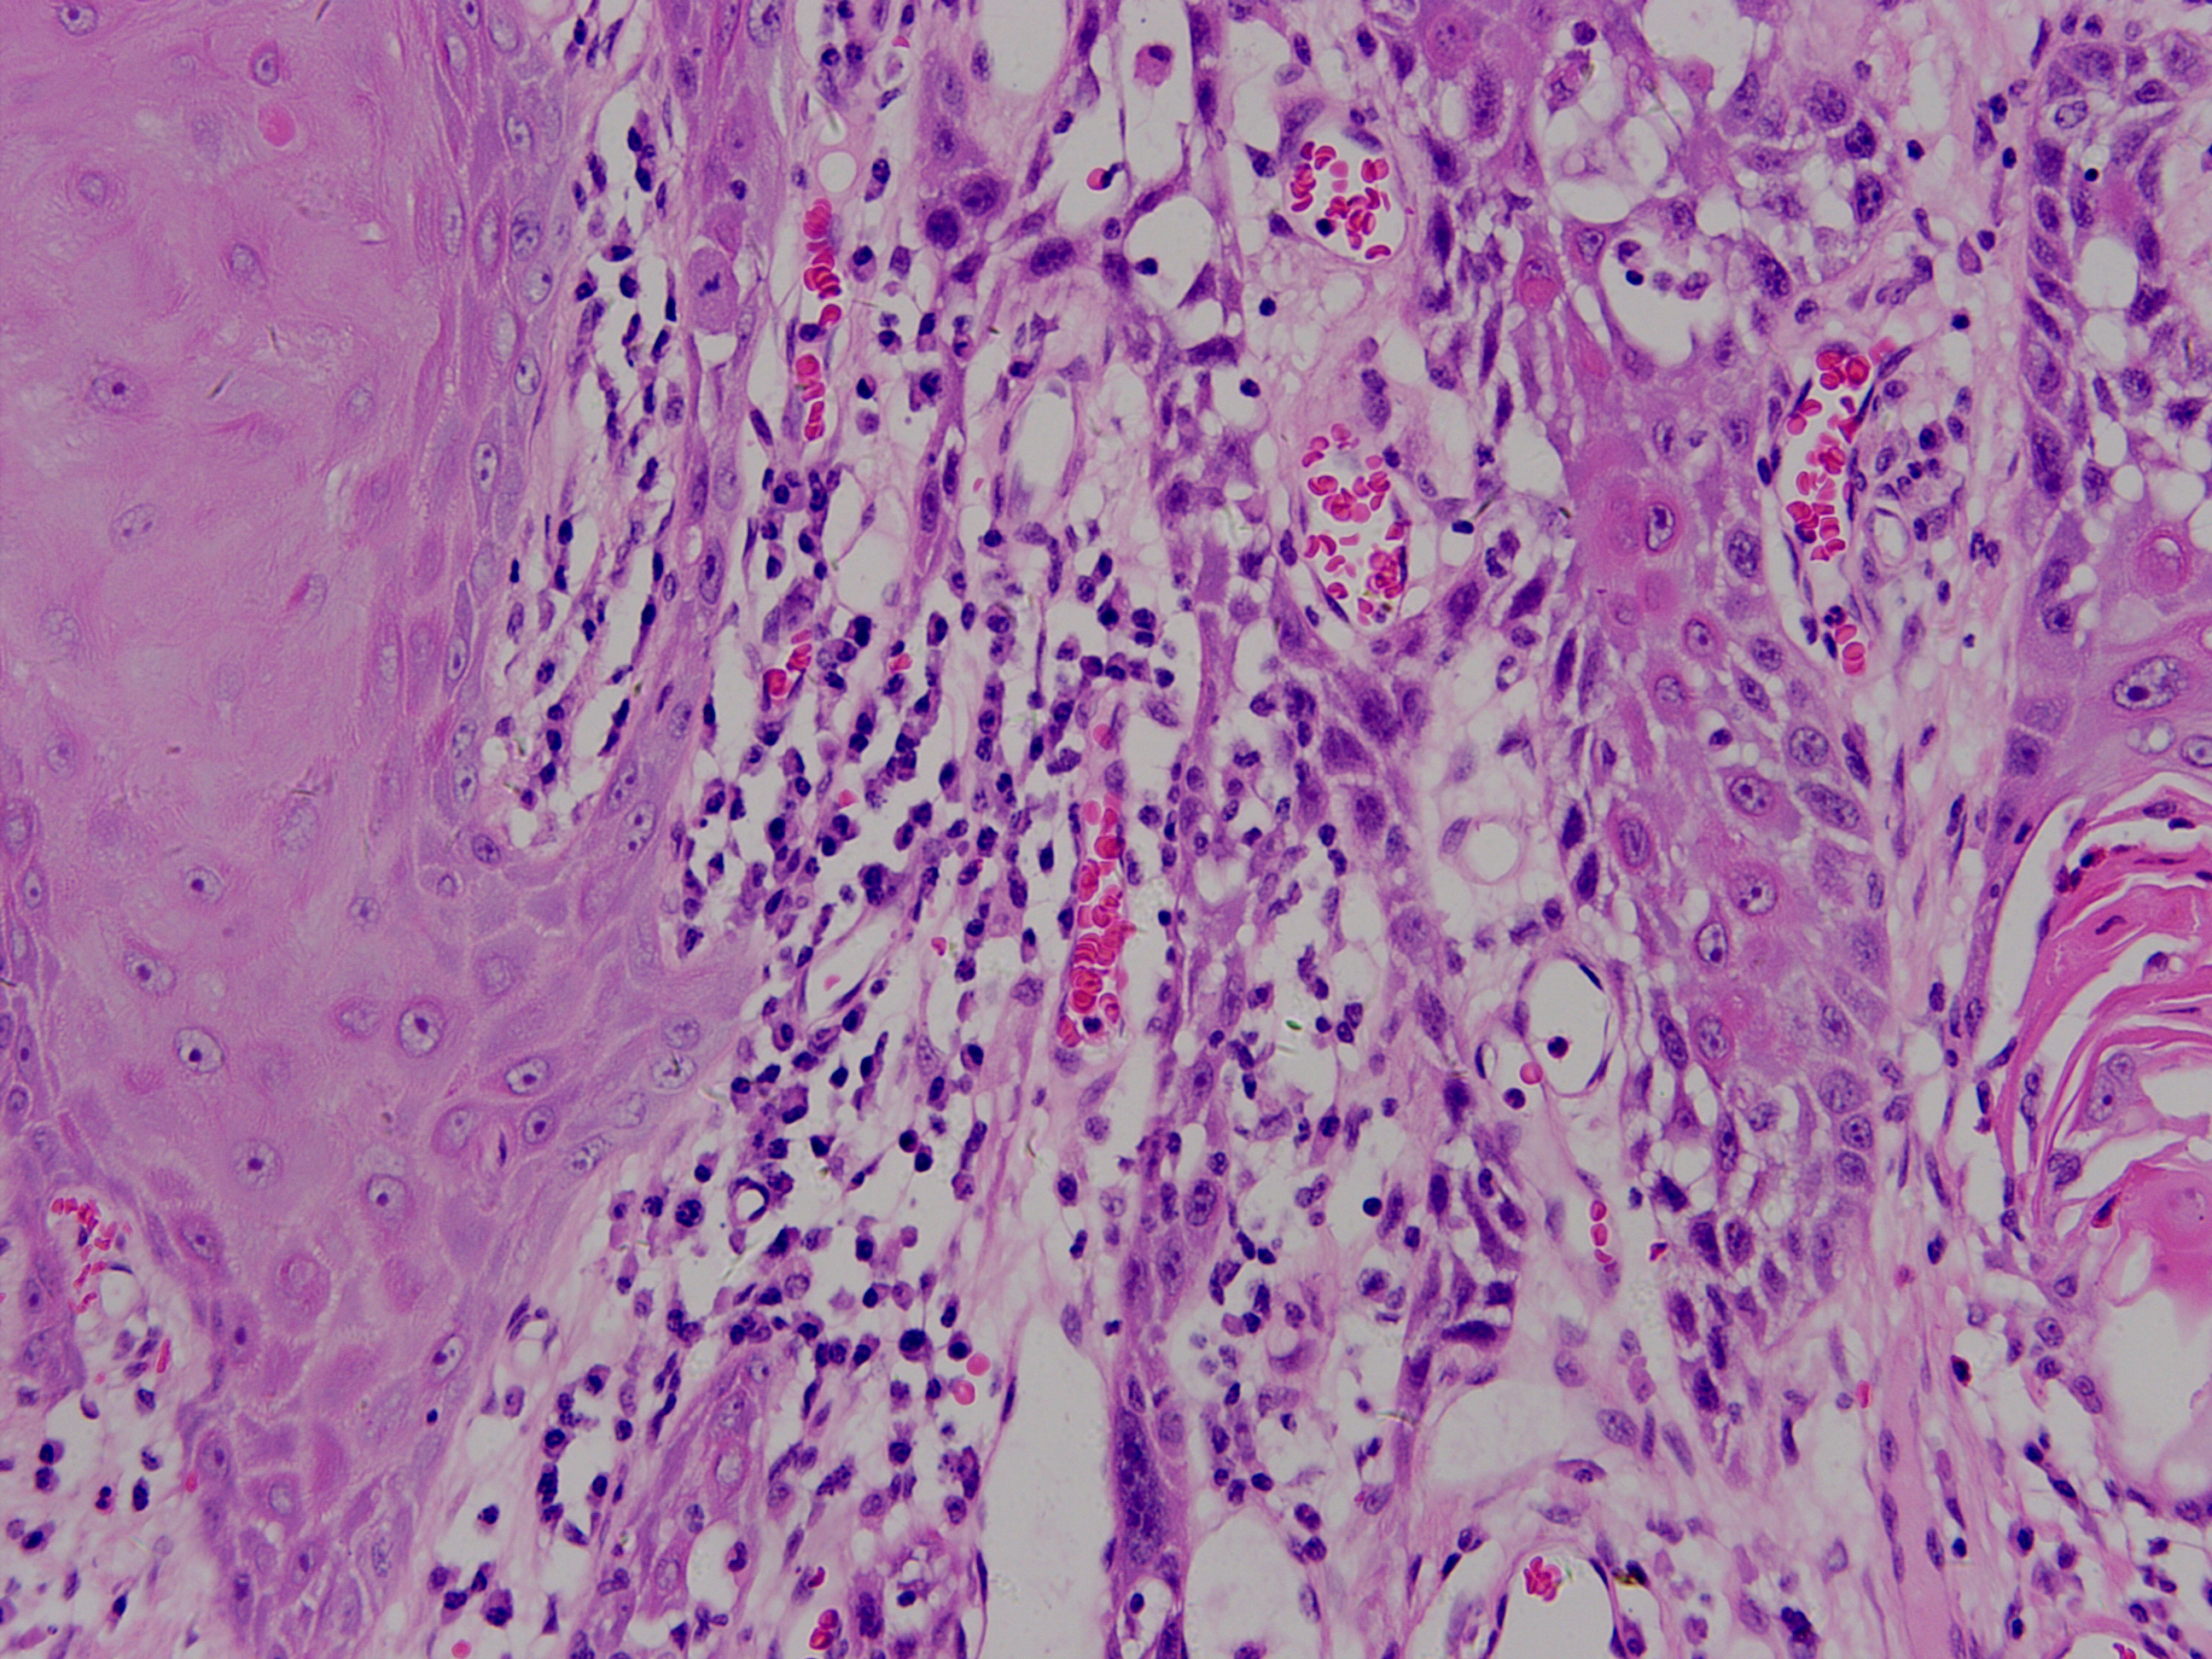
View 1: total magnification 200×.
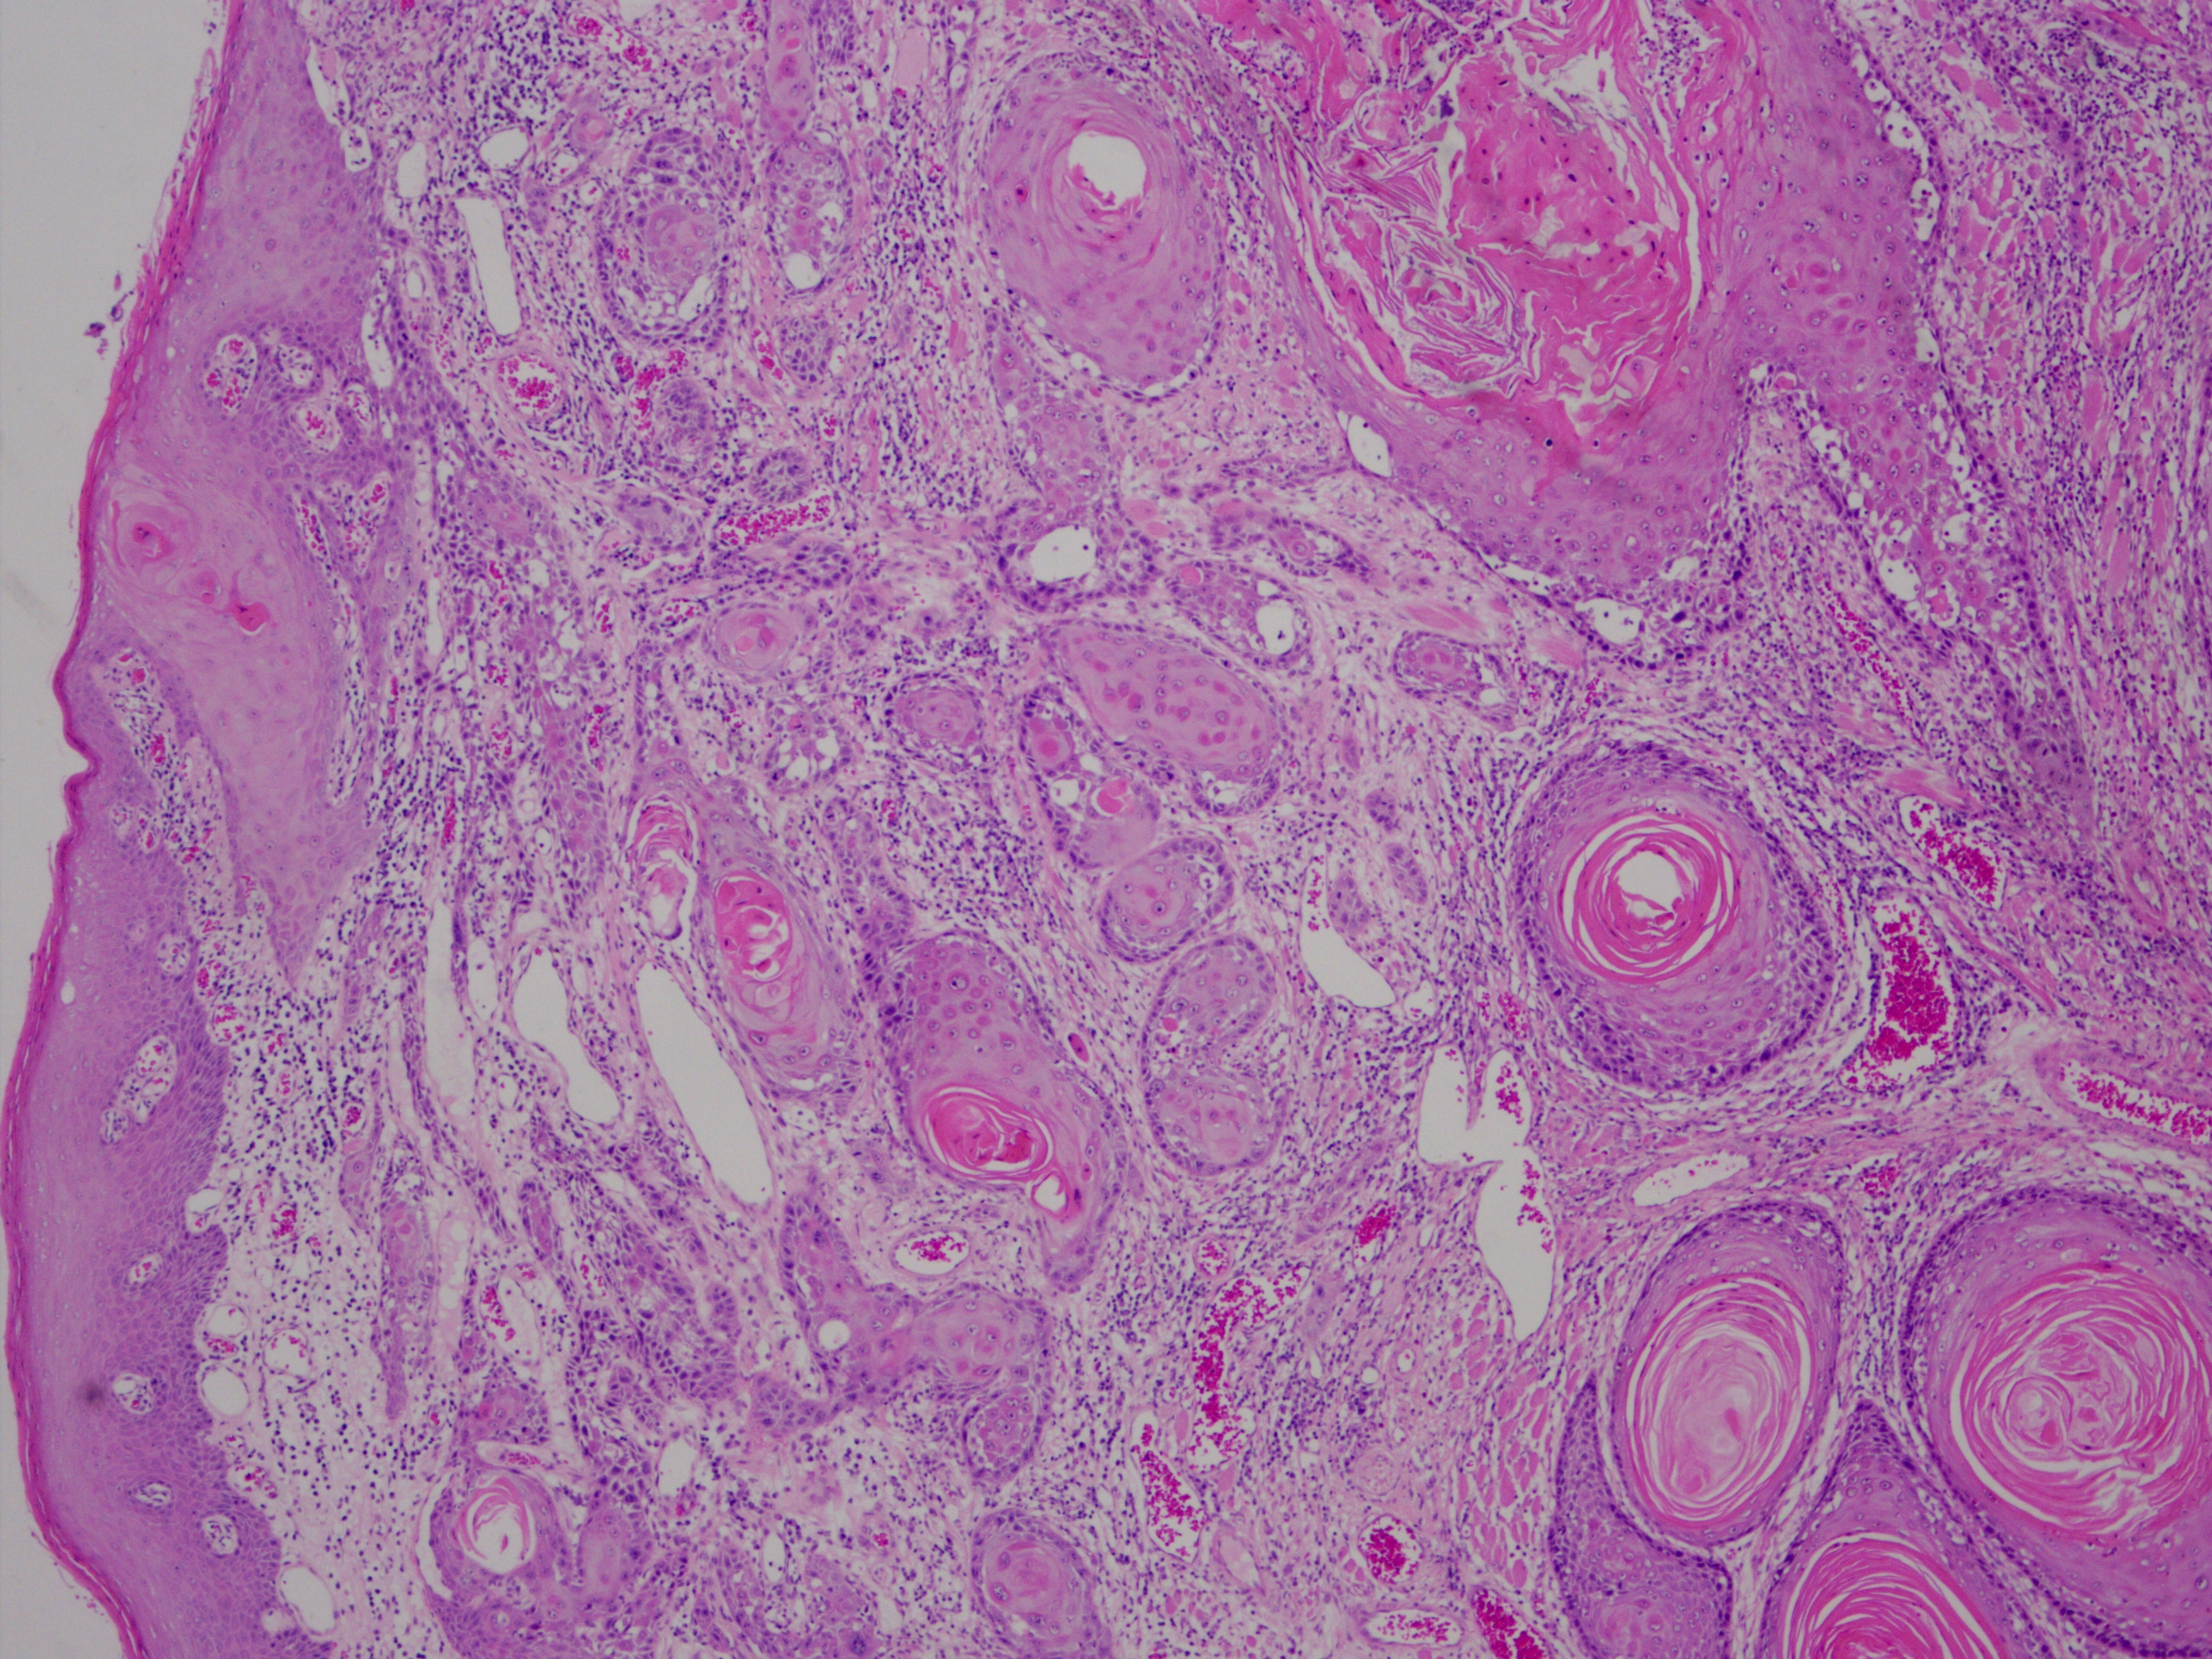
View 2: total magnification 40×.
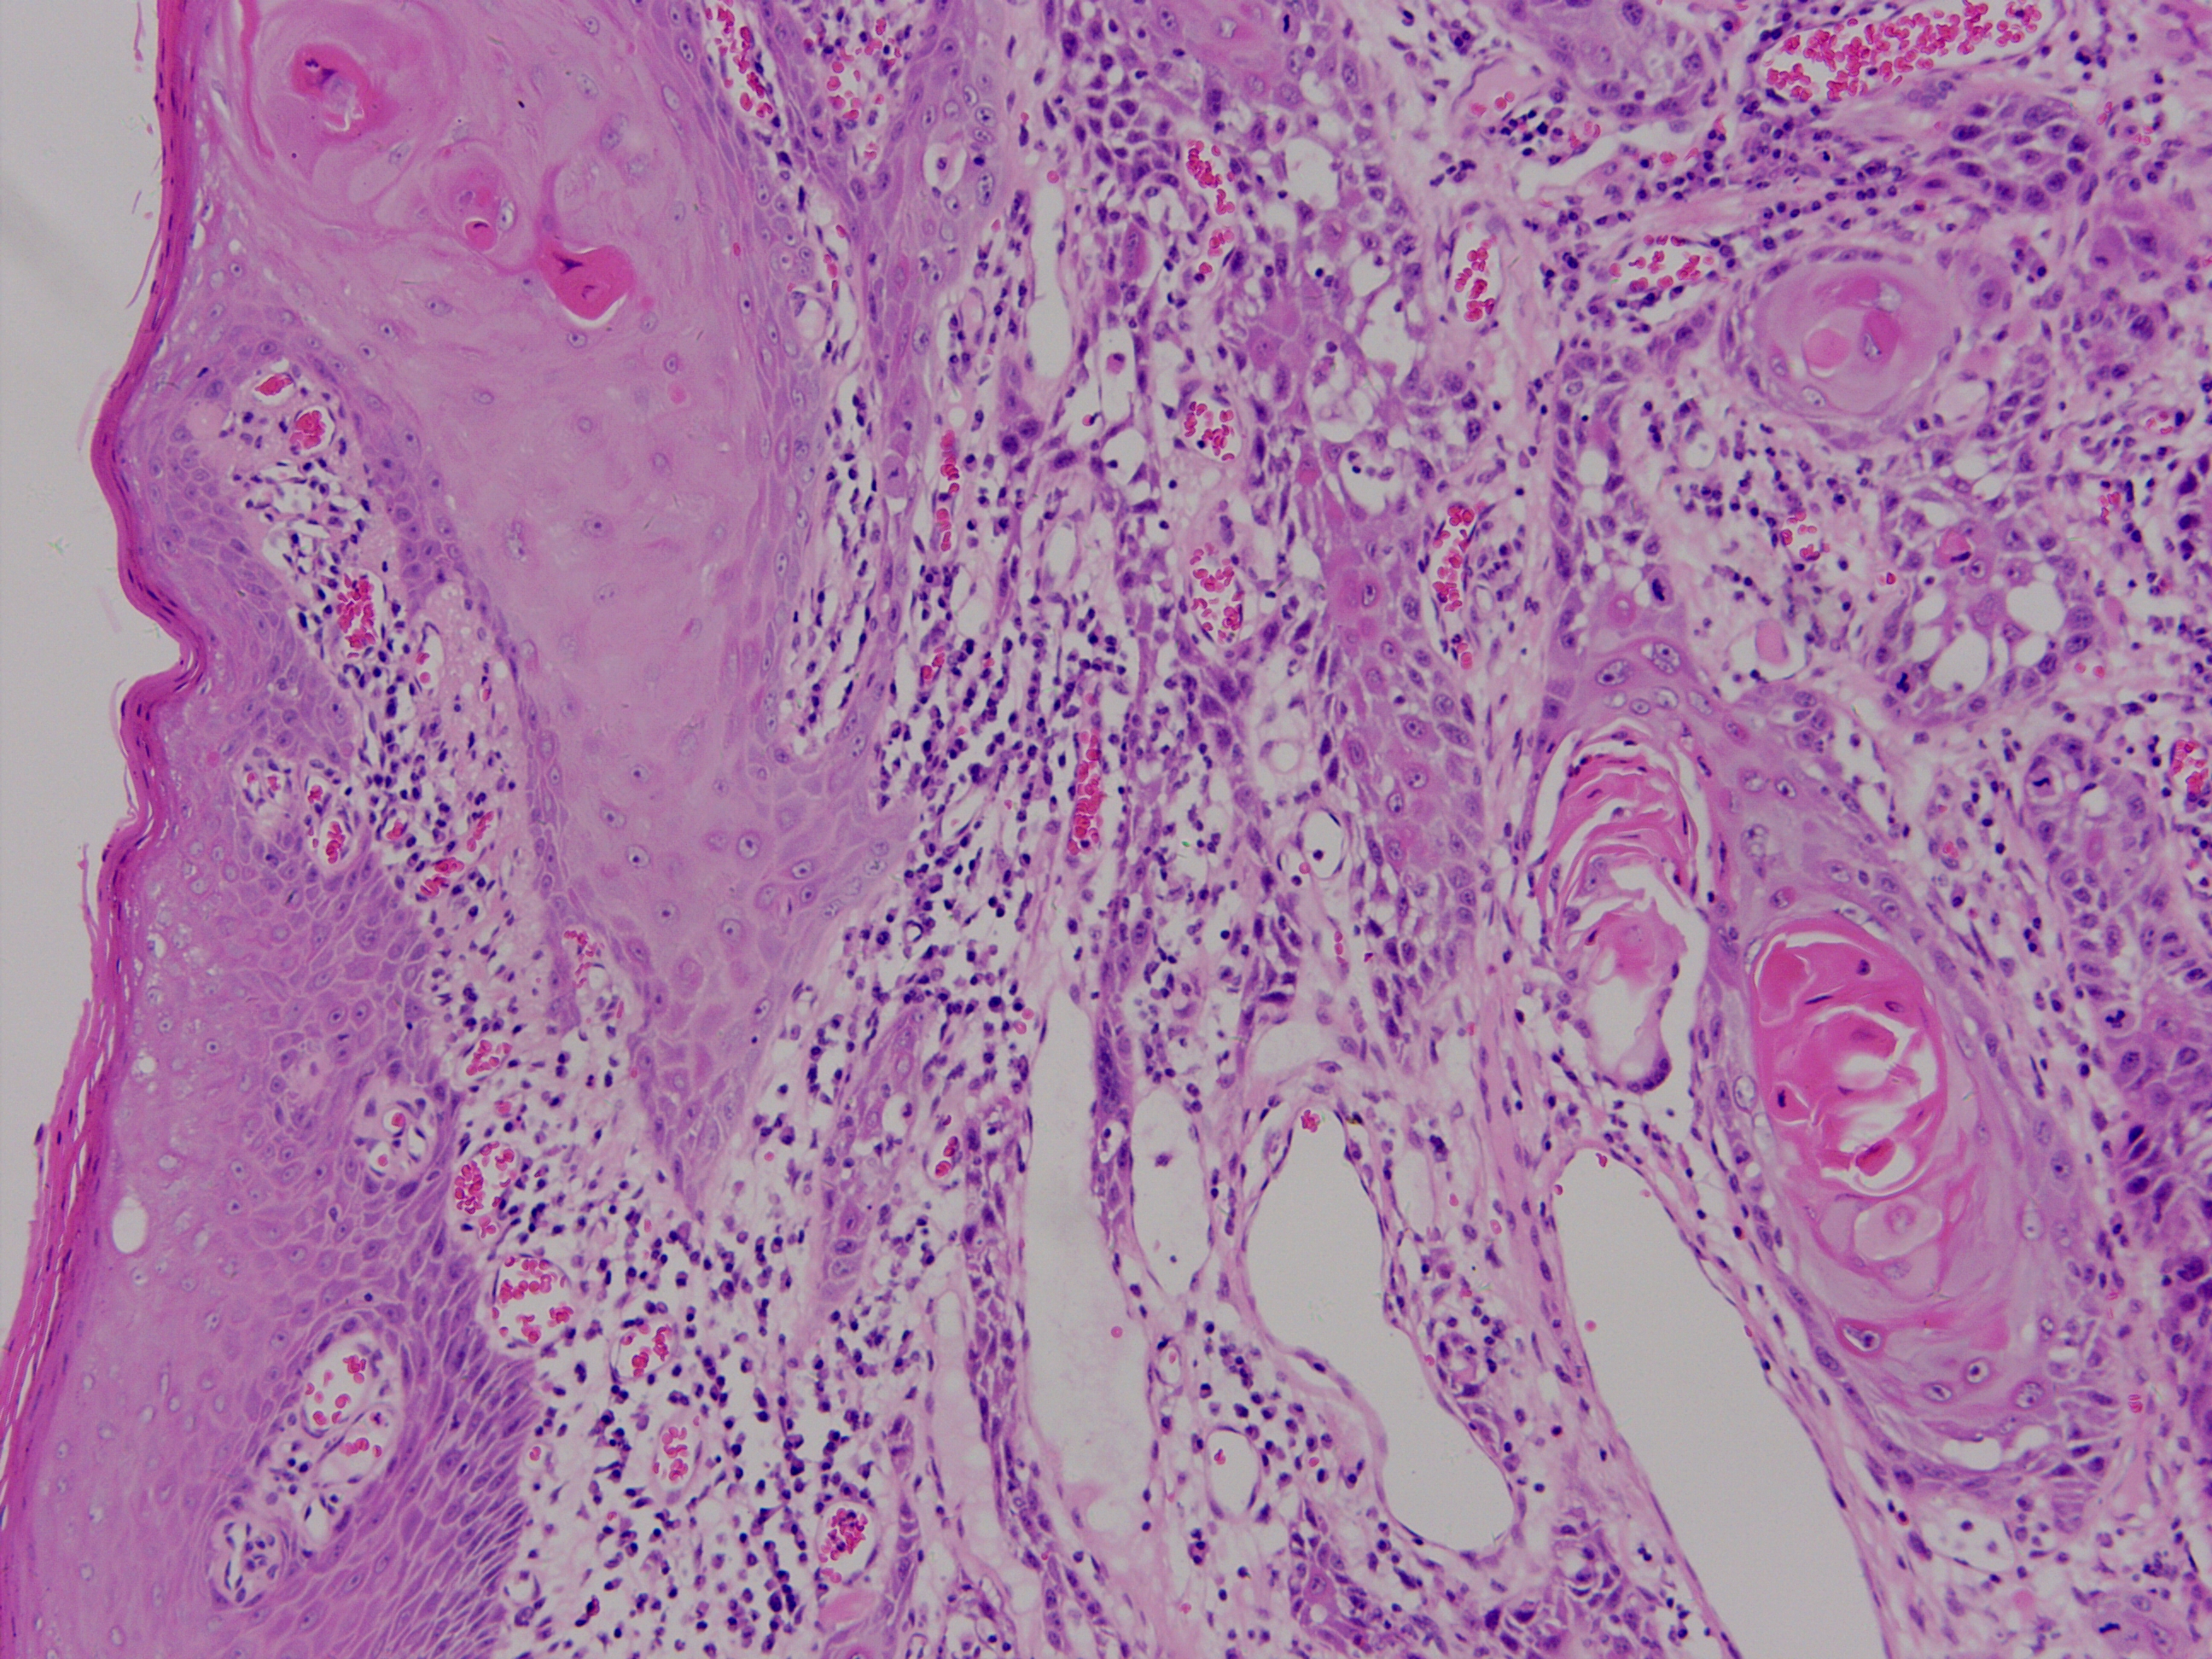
View 3: total magnification 100×.
H&E-stained tissue from a patient who had surgery for a lesion of the tongue. The photos show the lesion.
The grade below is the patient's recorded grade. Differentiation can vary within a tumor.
{
  "diagnosis": "oral squamous cell carcinoma",
  "differentiation": "well differentiated"
}